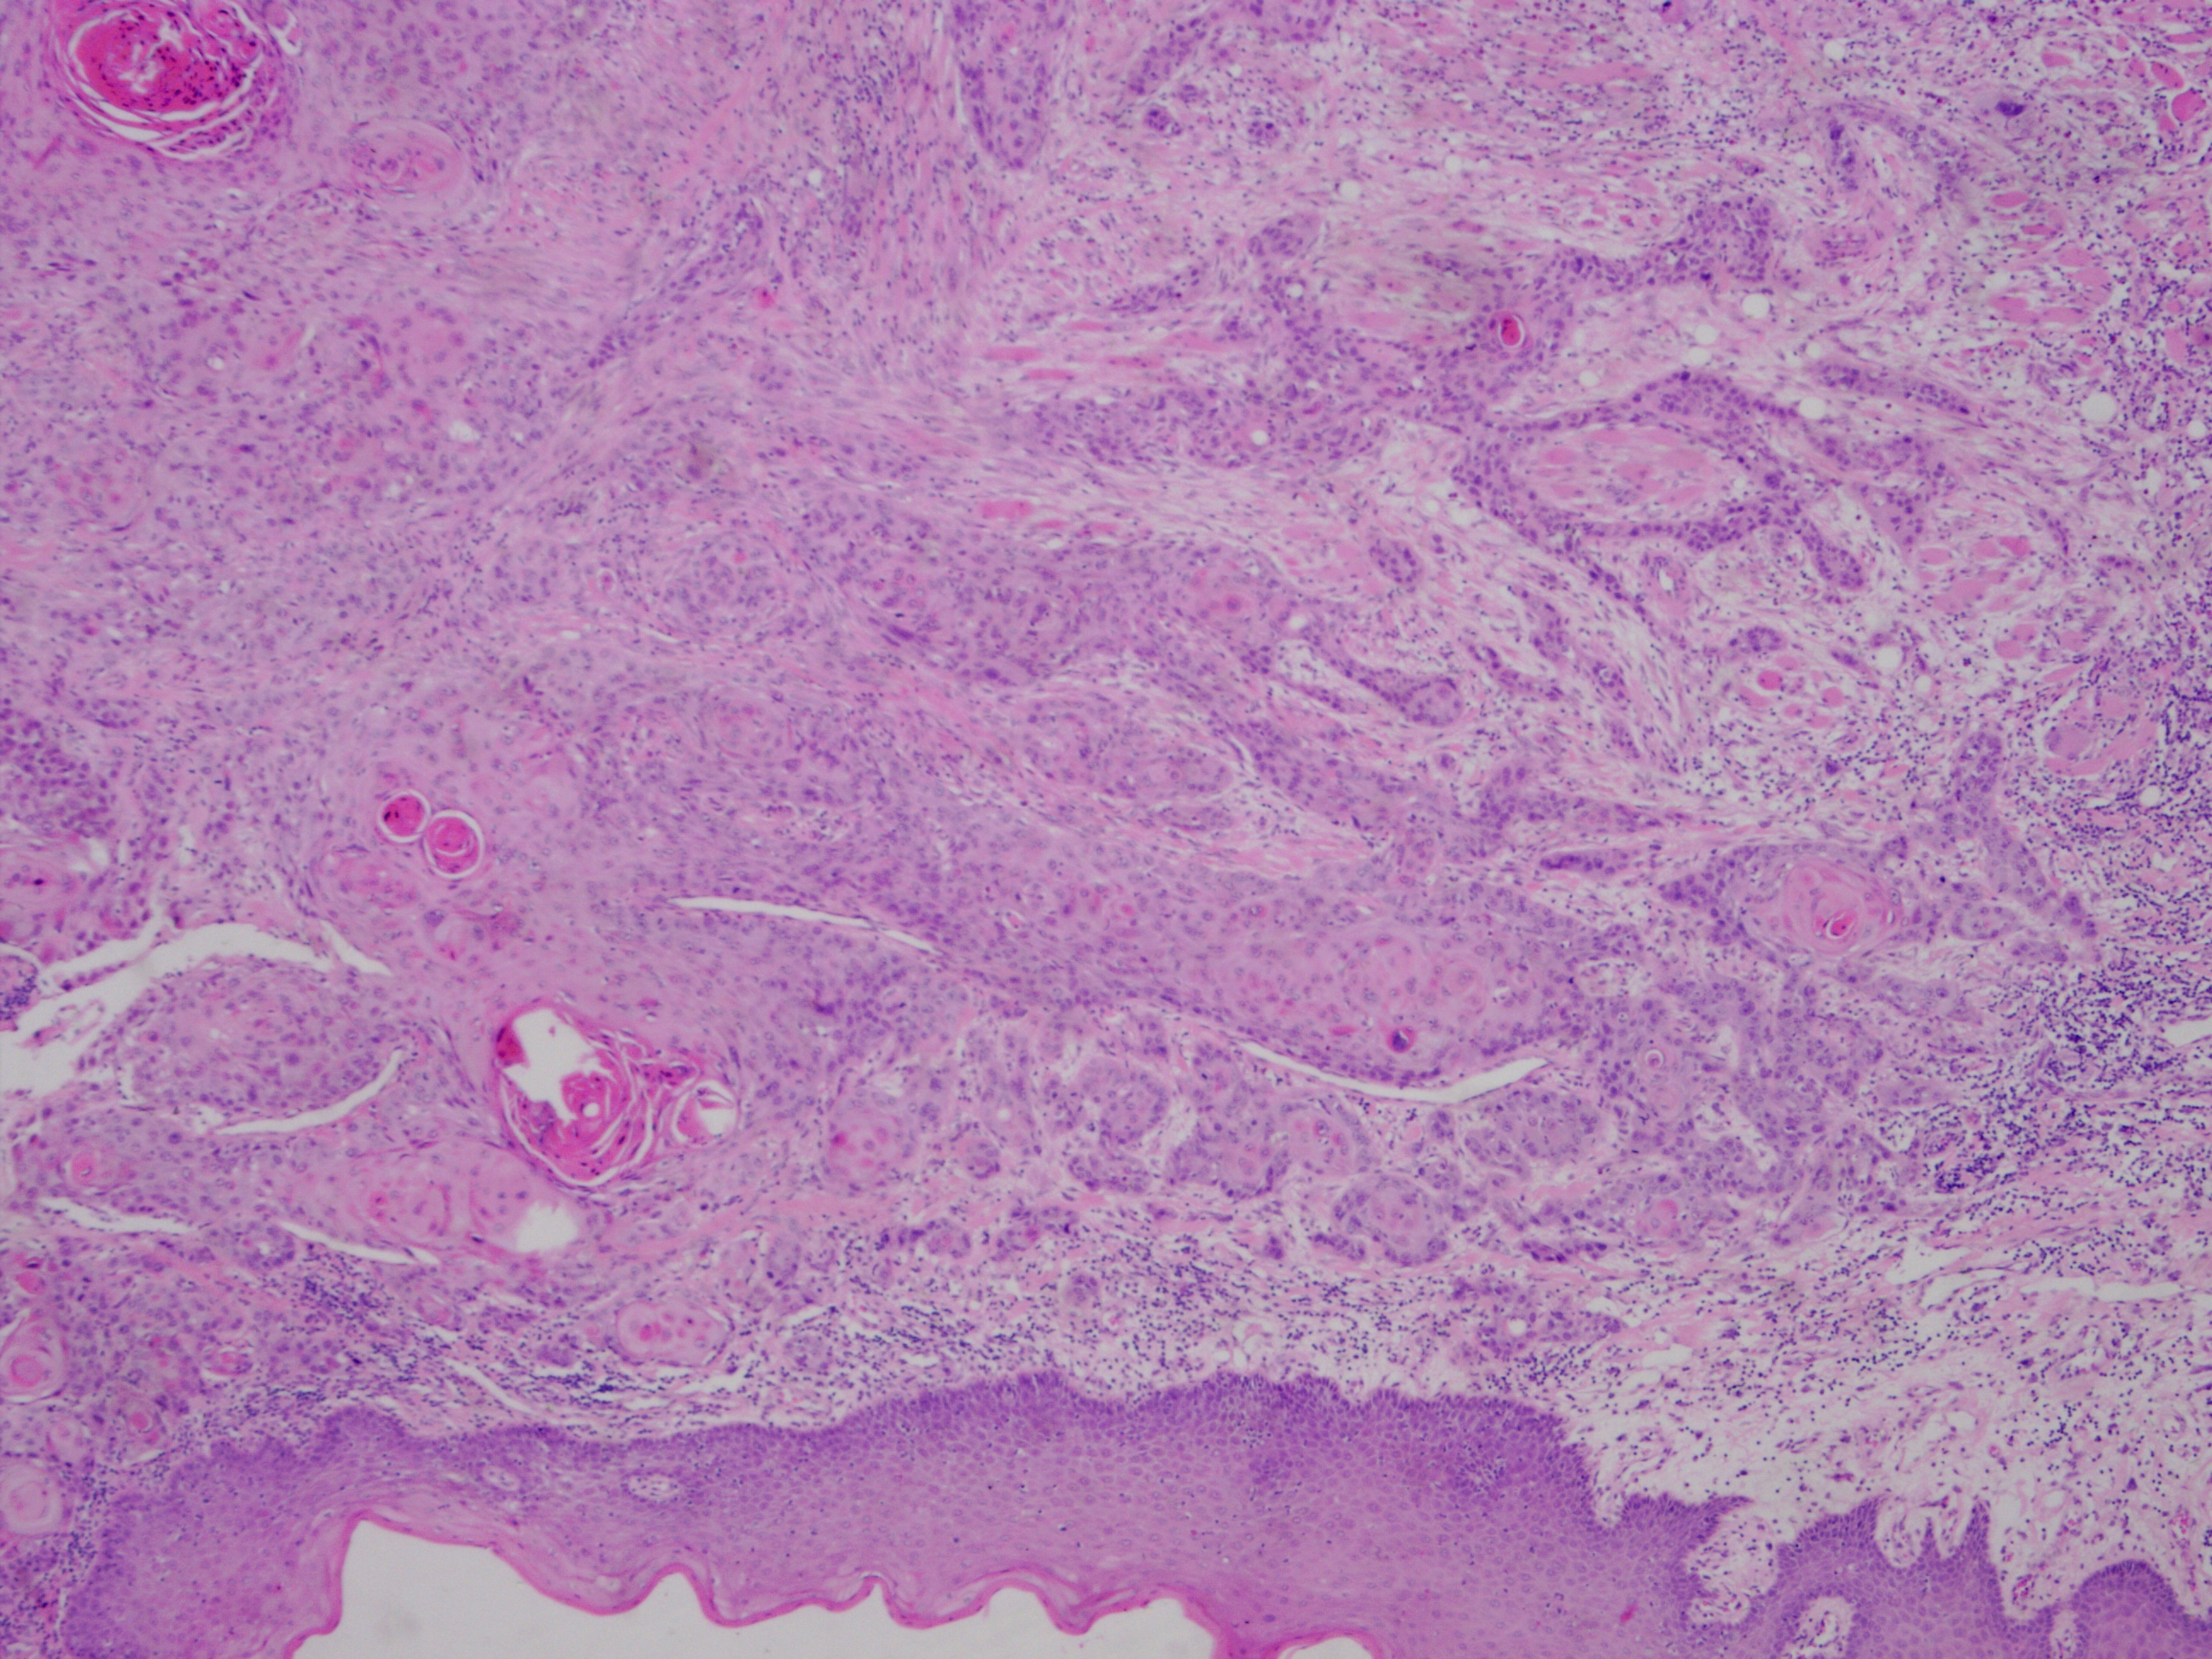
View 1: 4x objective.
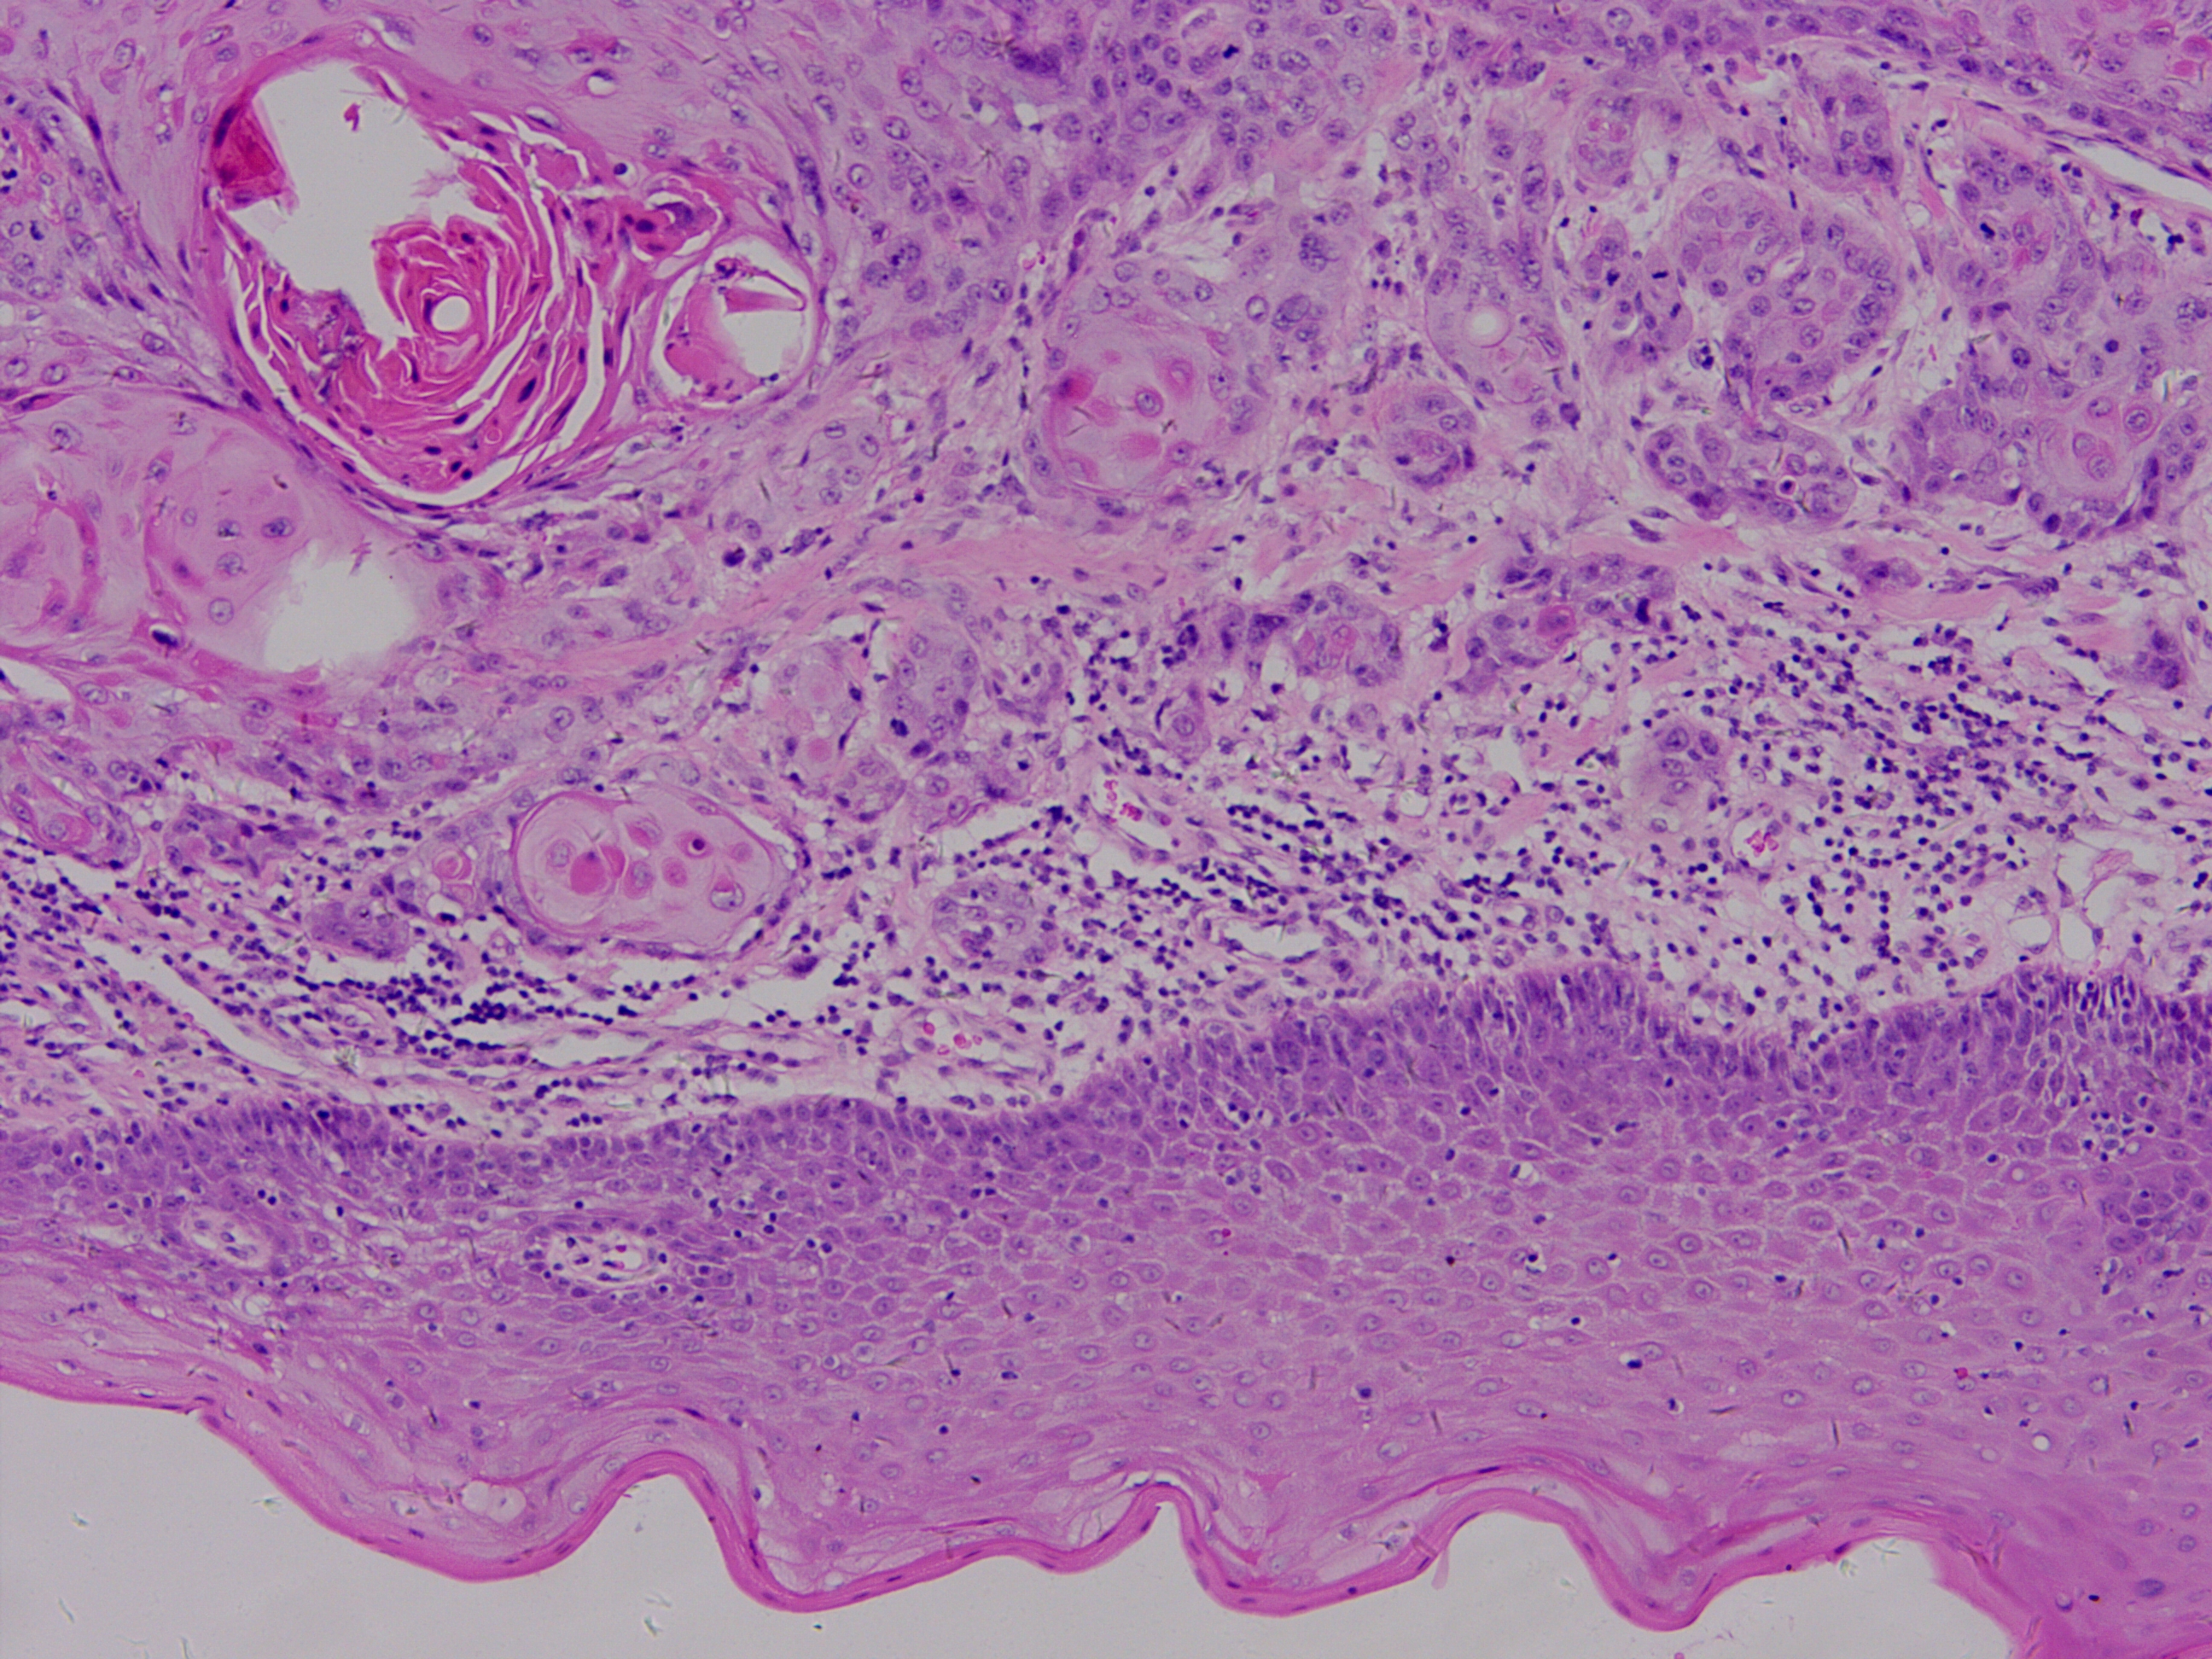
View 2: 10x objective.
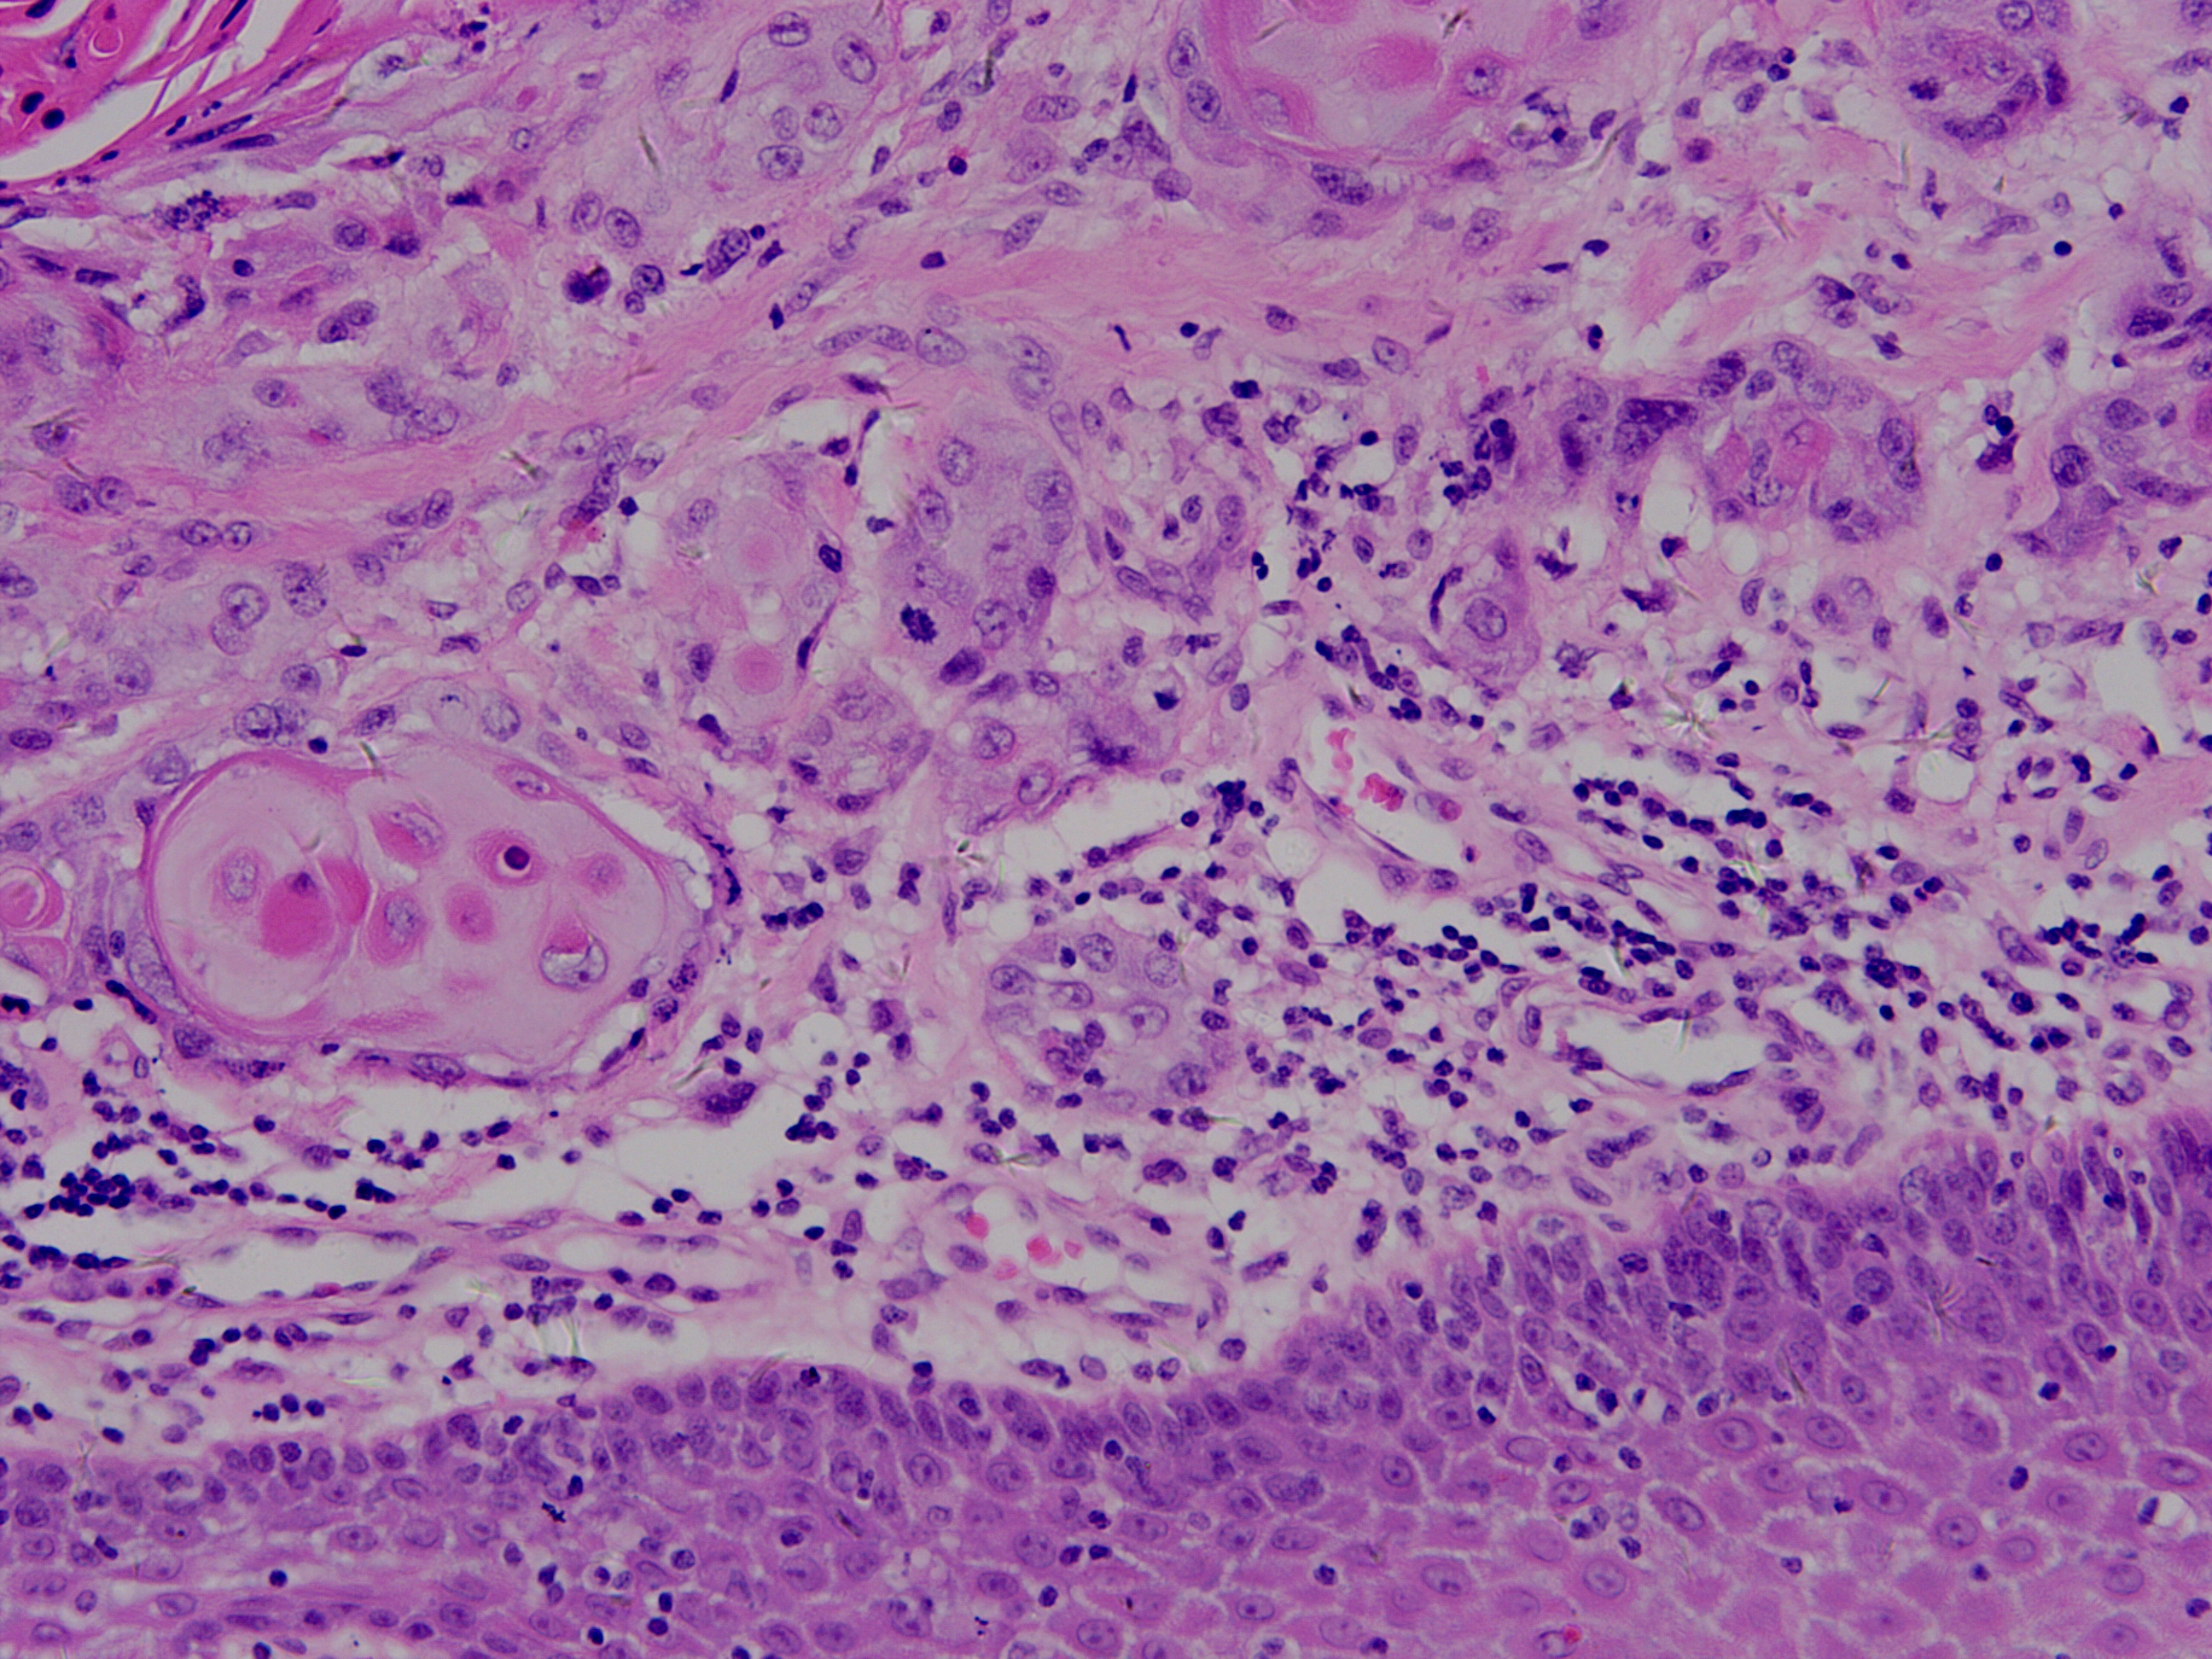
View 3: 20x objective.
Paraffin section from the tongue, H&E: three views of one area from the tumor.
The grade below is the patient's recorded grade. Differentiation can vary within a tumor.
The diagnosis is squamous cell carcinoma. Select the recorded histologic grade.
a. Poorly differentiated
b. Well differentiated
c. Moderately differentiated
Answer: c. Moderately differentiated.